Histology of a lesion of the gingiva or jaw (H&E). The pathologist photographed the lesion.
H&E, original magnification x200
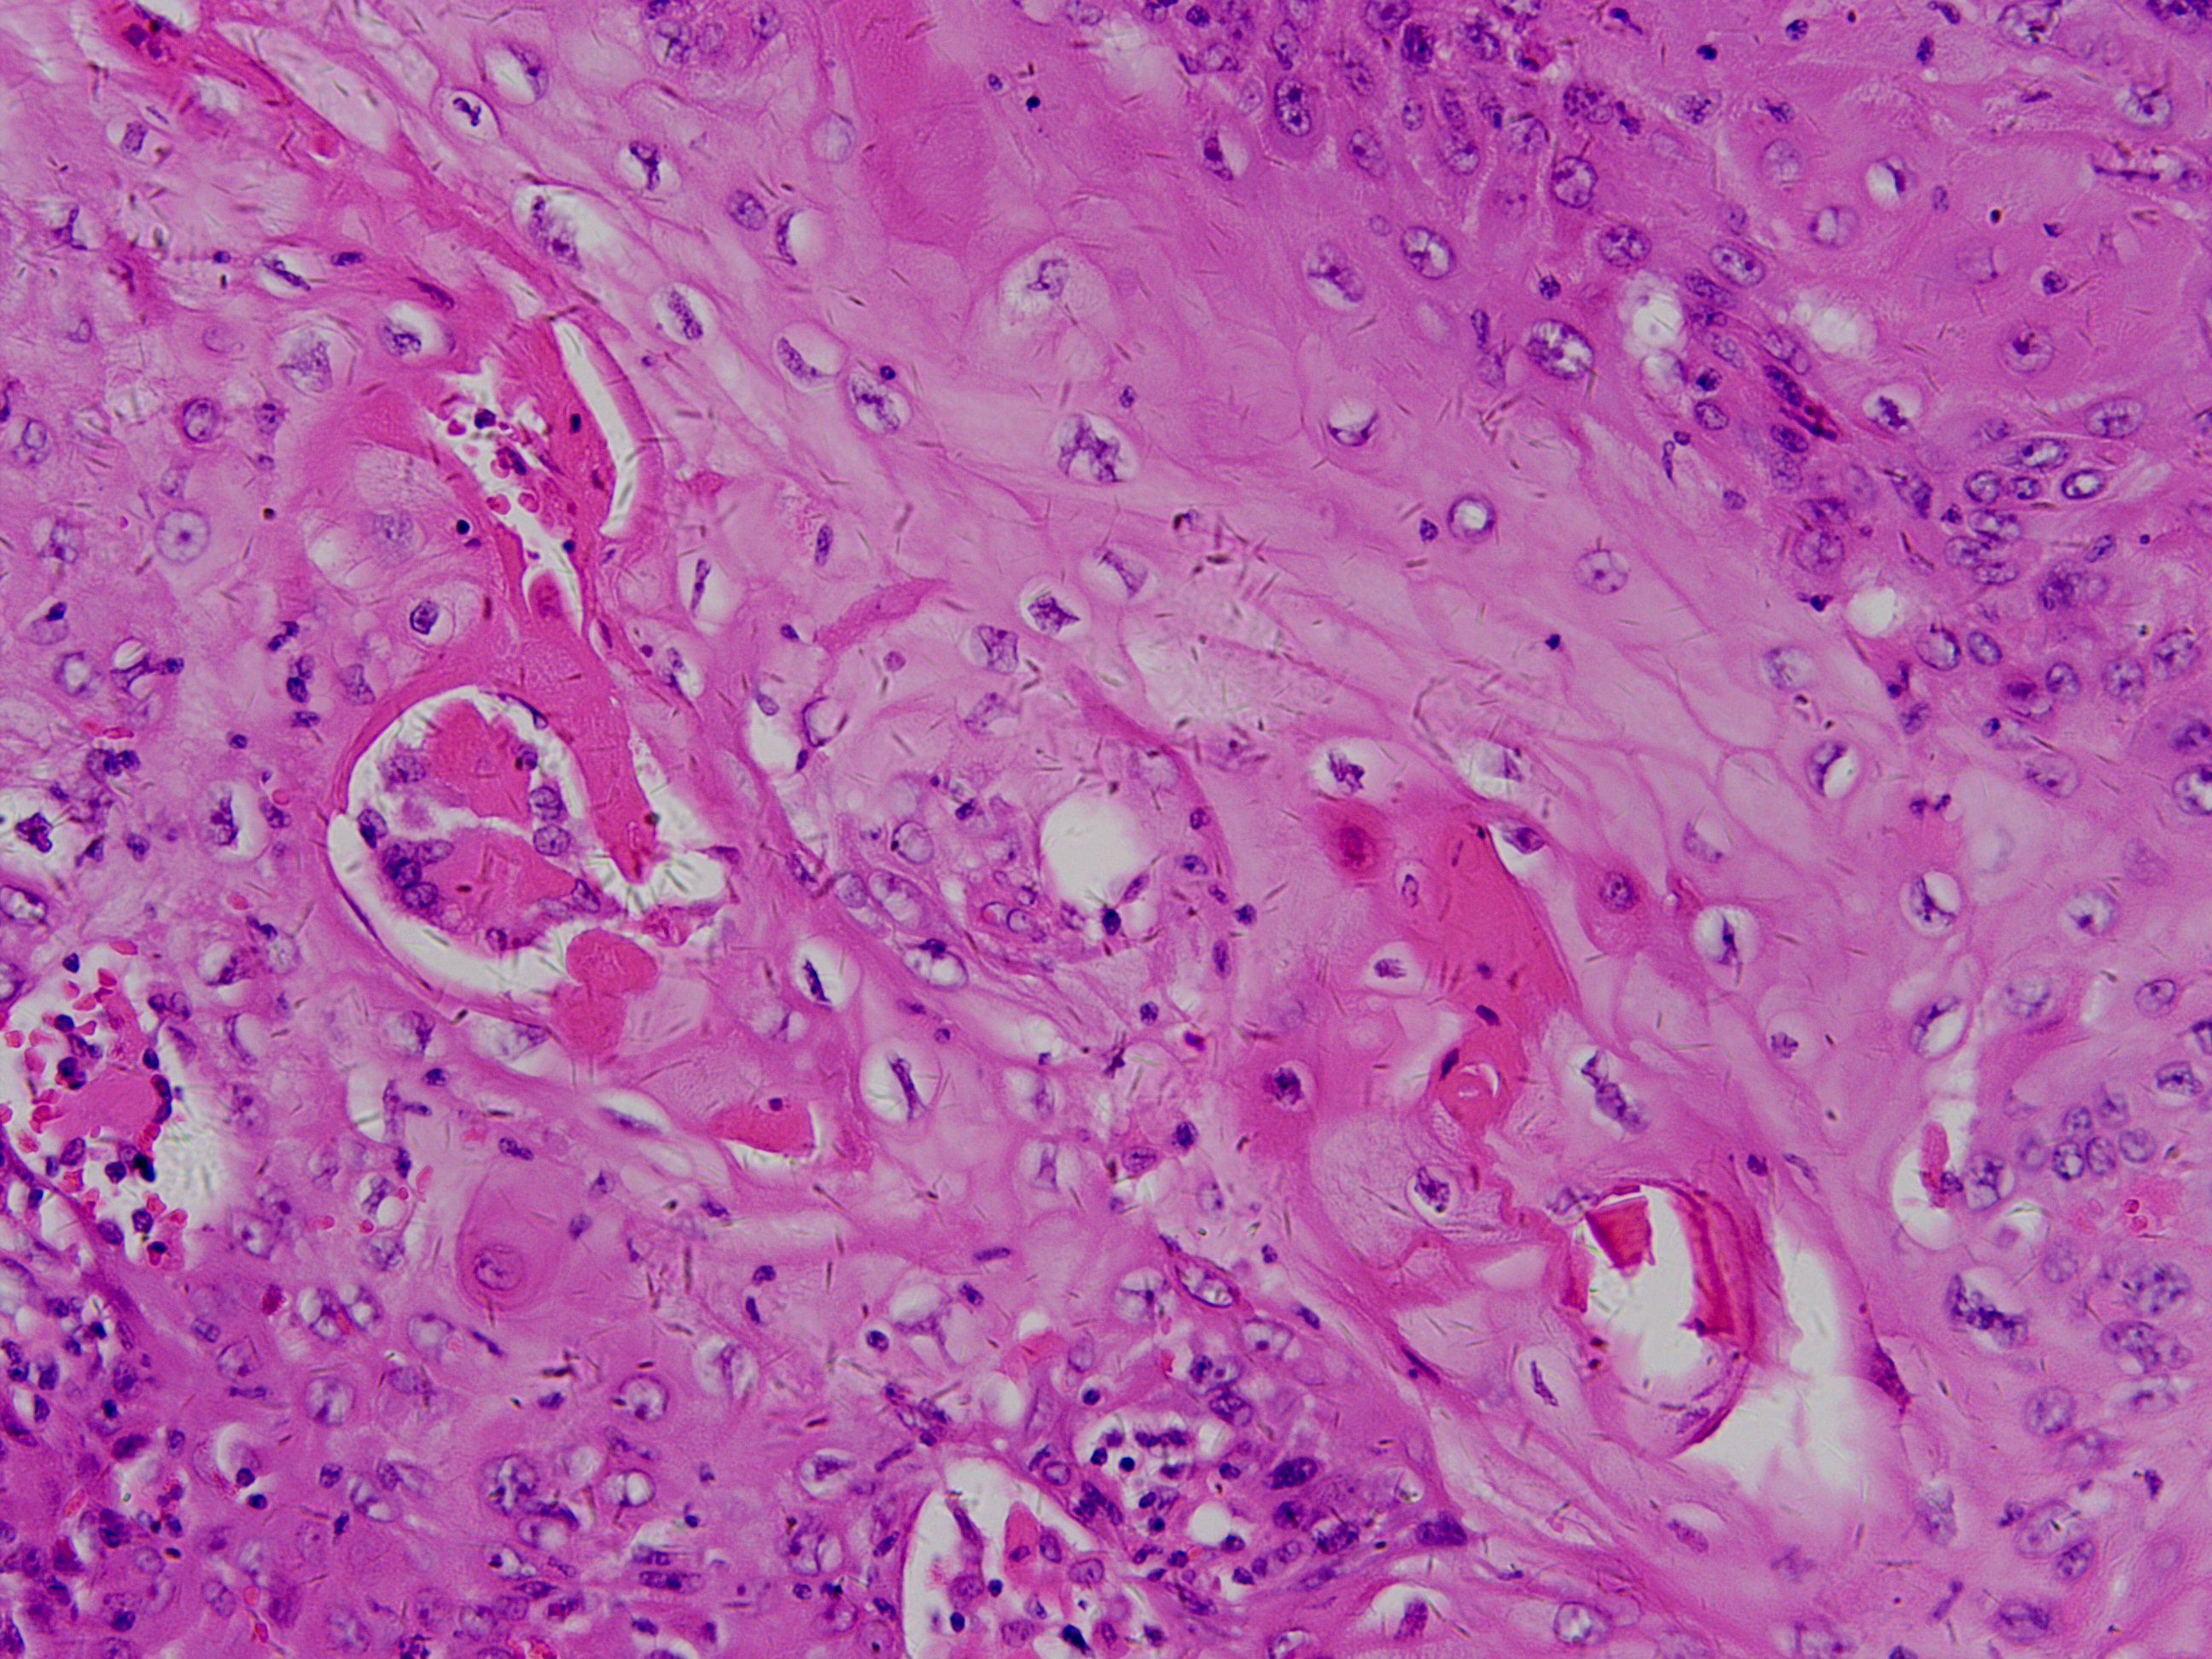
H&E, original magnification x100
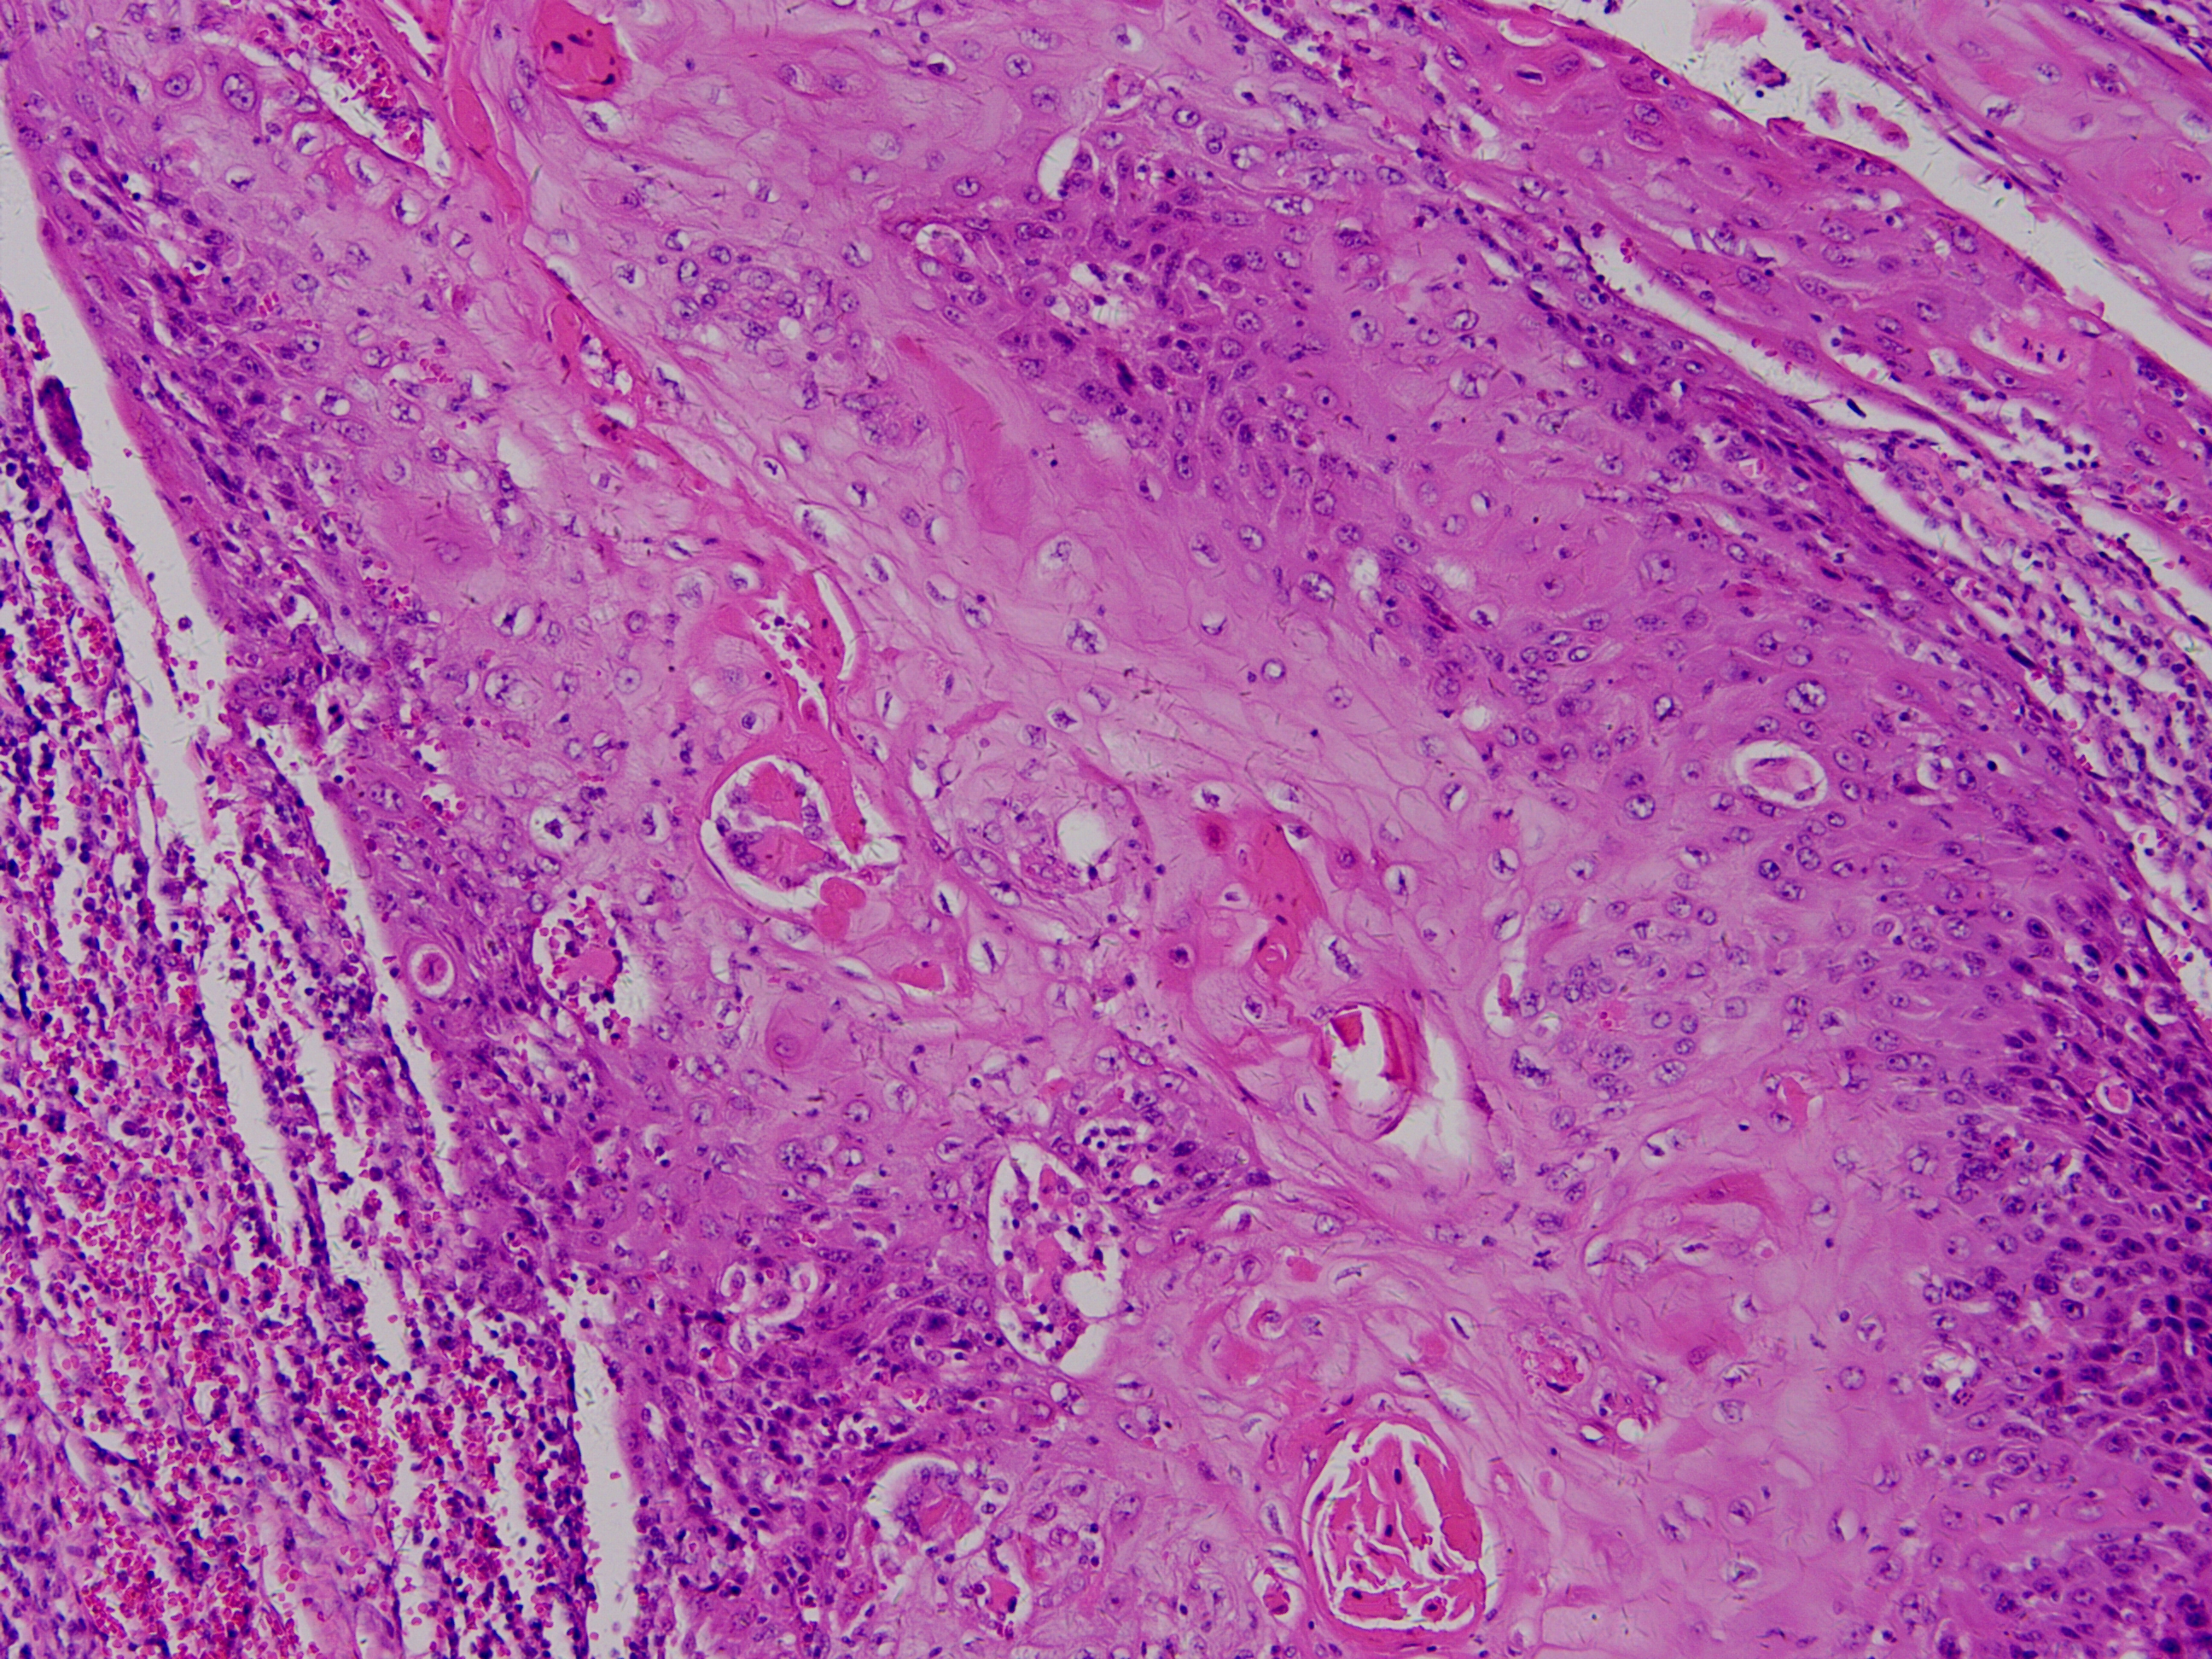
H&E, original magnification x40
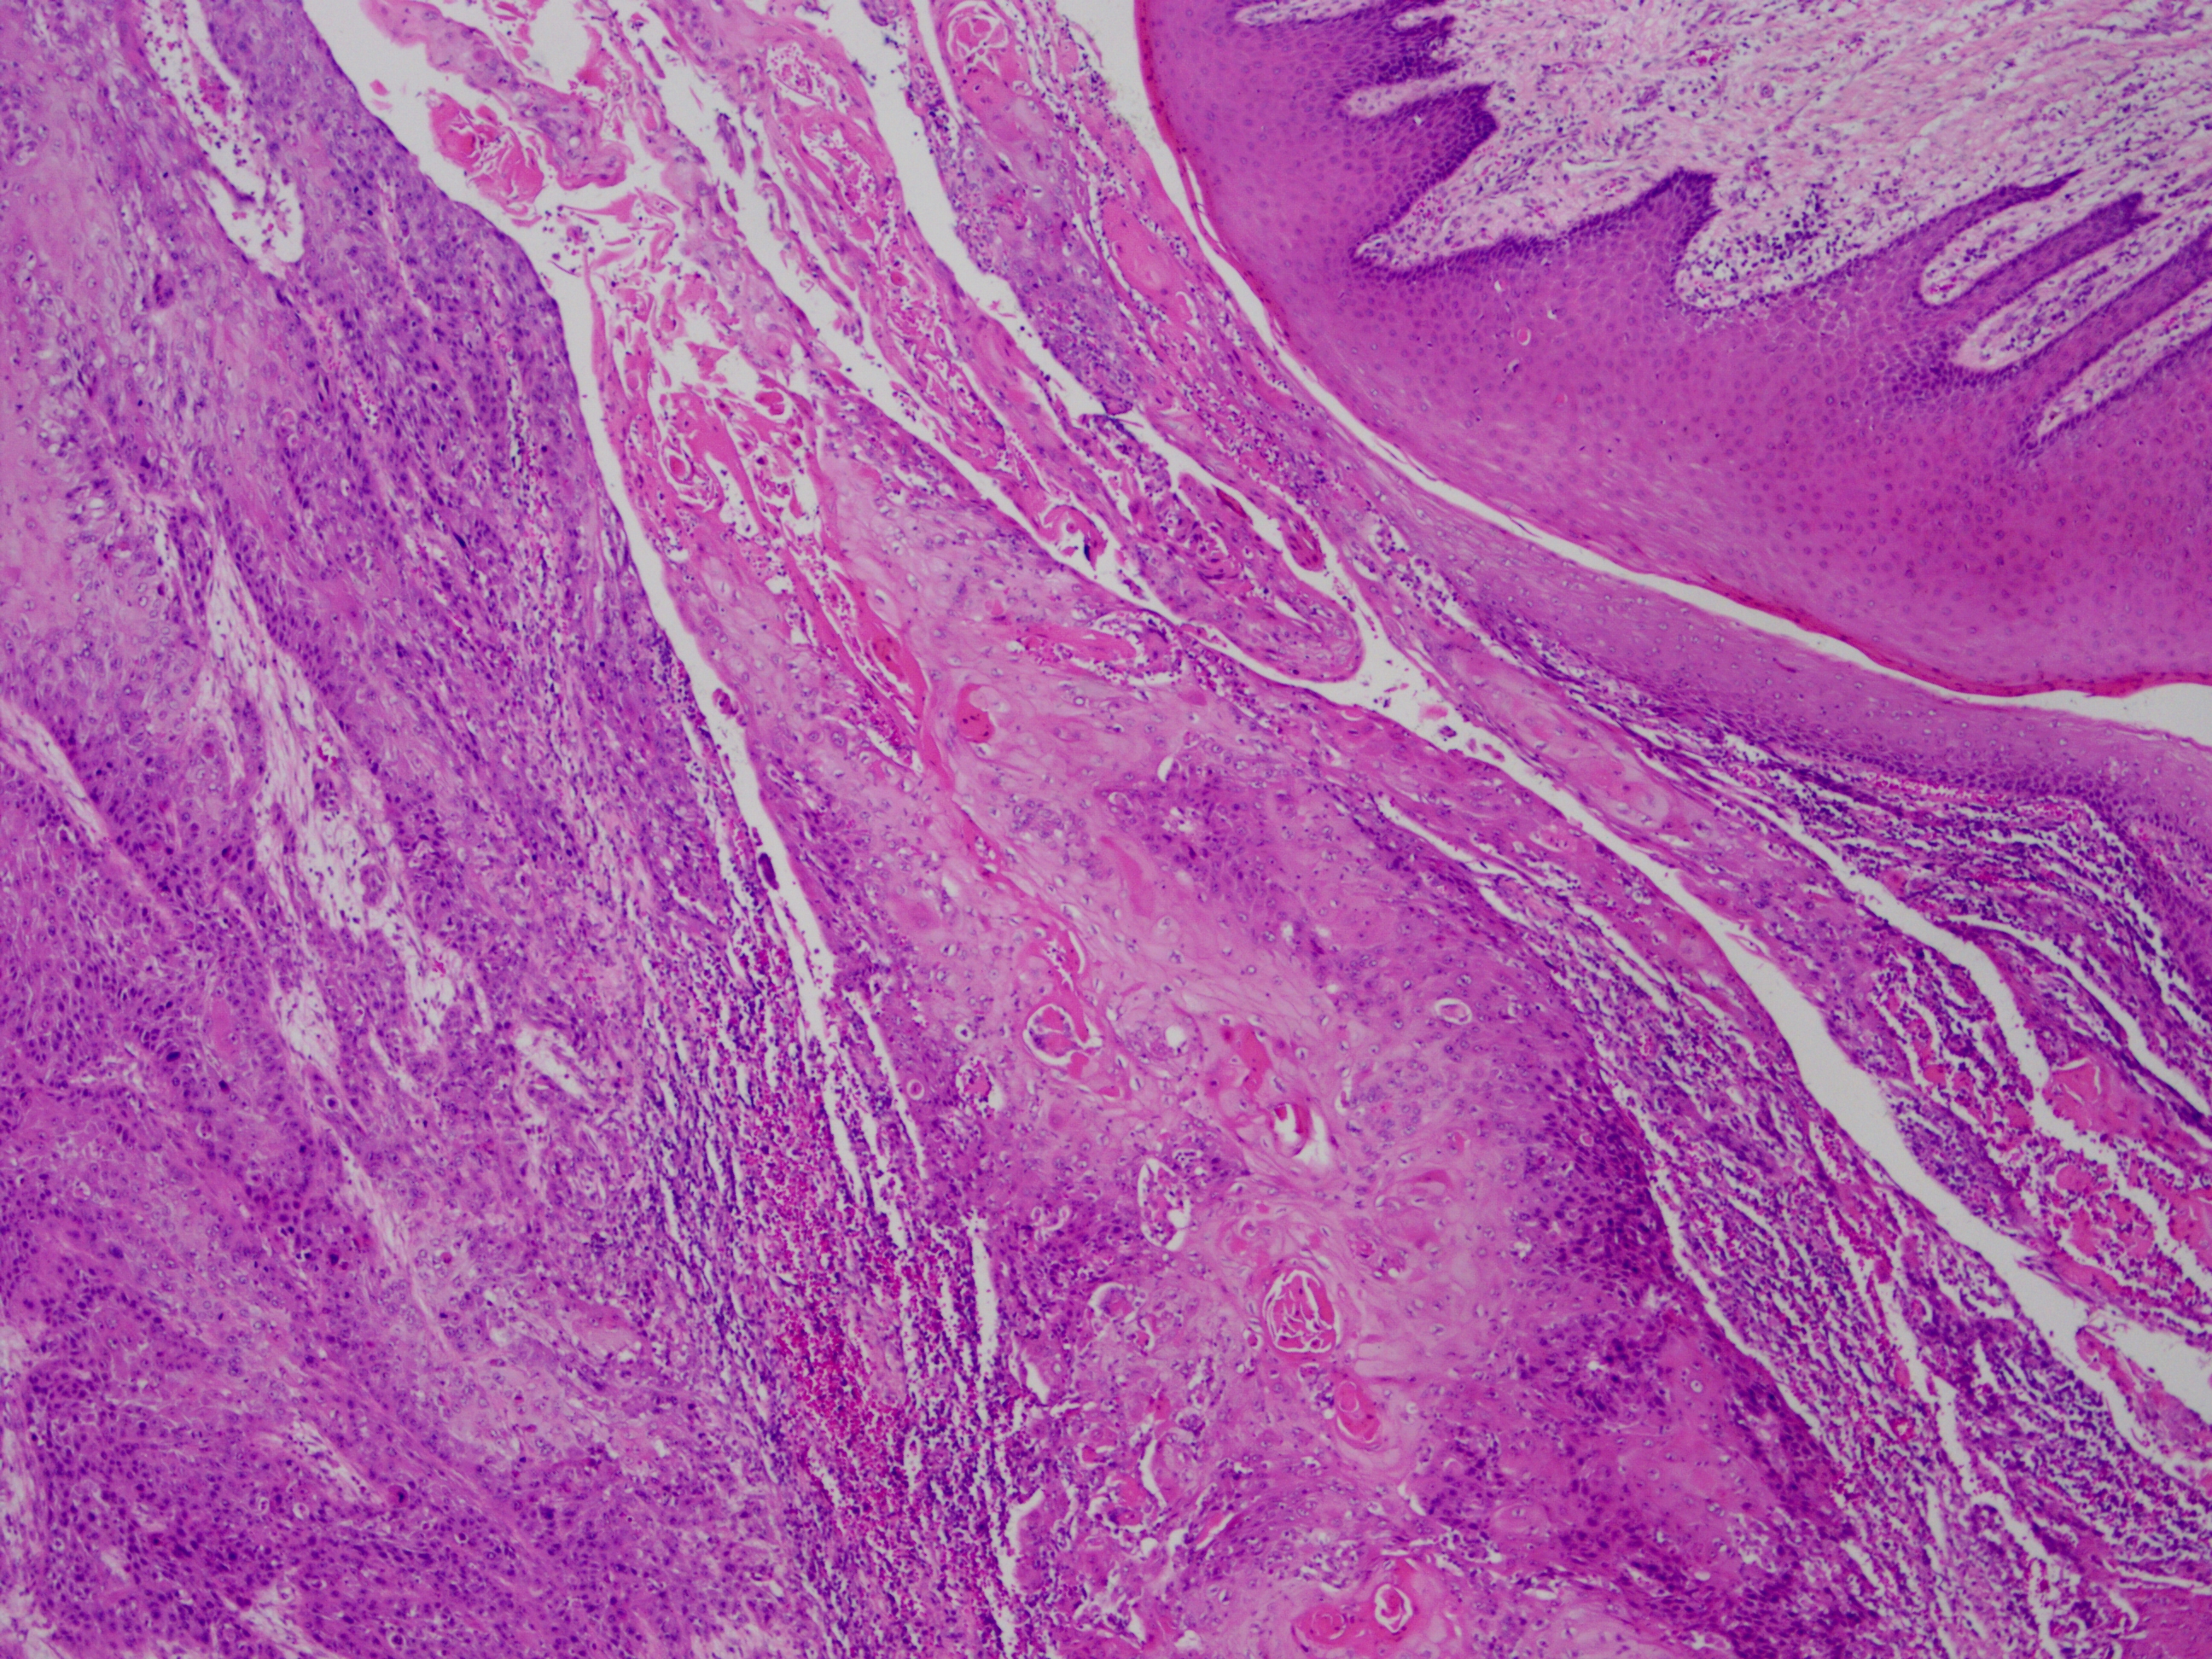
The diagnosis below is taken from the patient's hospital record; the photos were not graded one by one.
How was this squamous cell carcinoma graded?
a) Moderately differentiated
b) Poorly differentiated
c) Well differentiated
Moderately differentiated (option a).